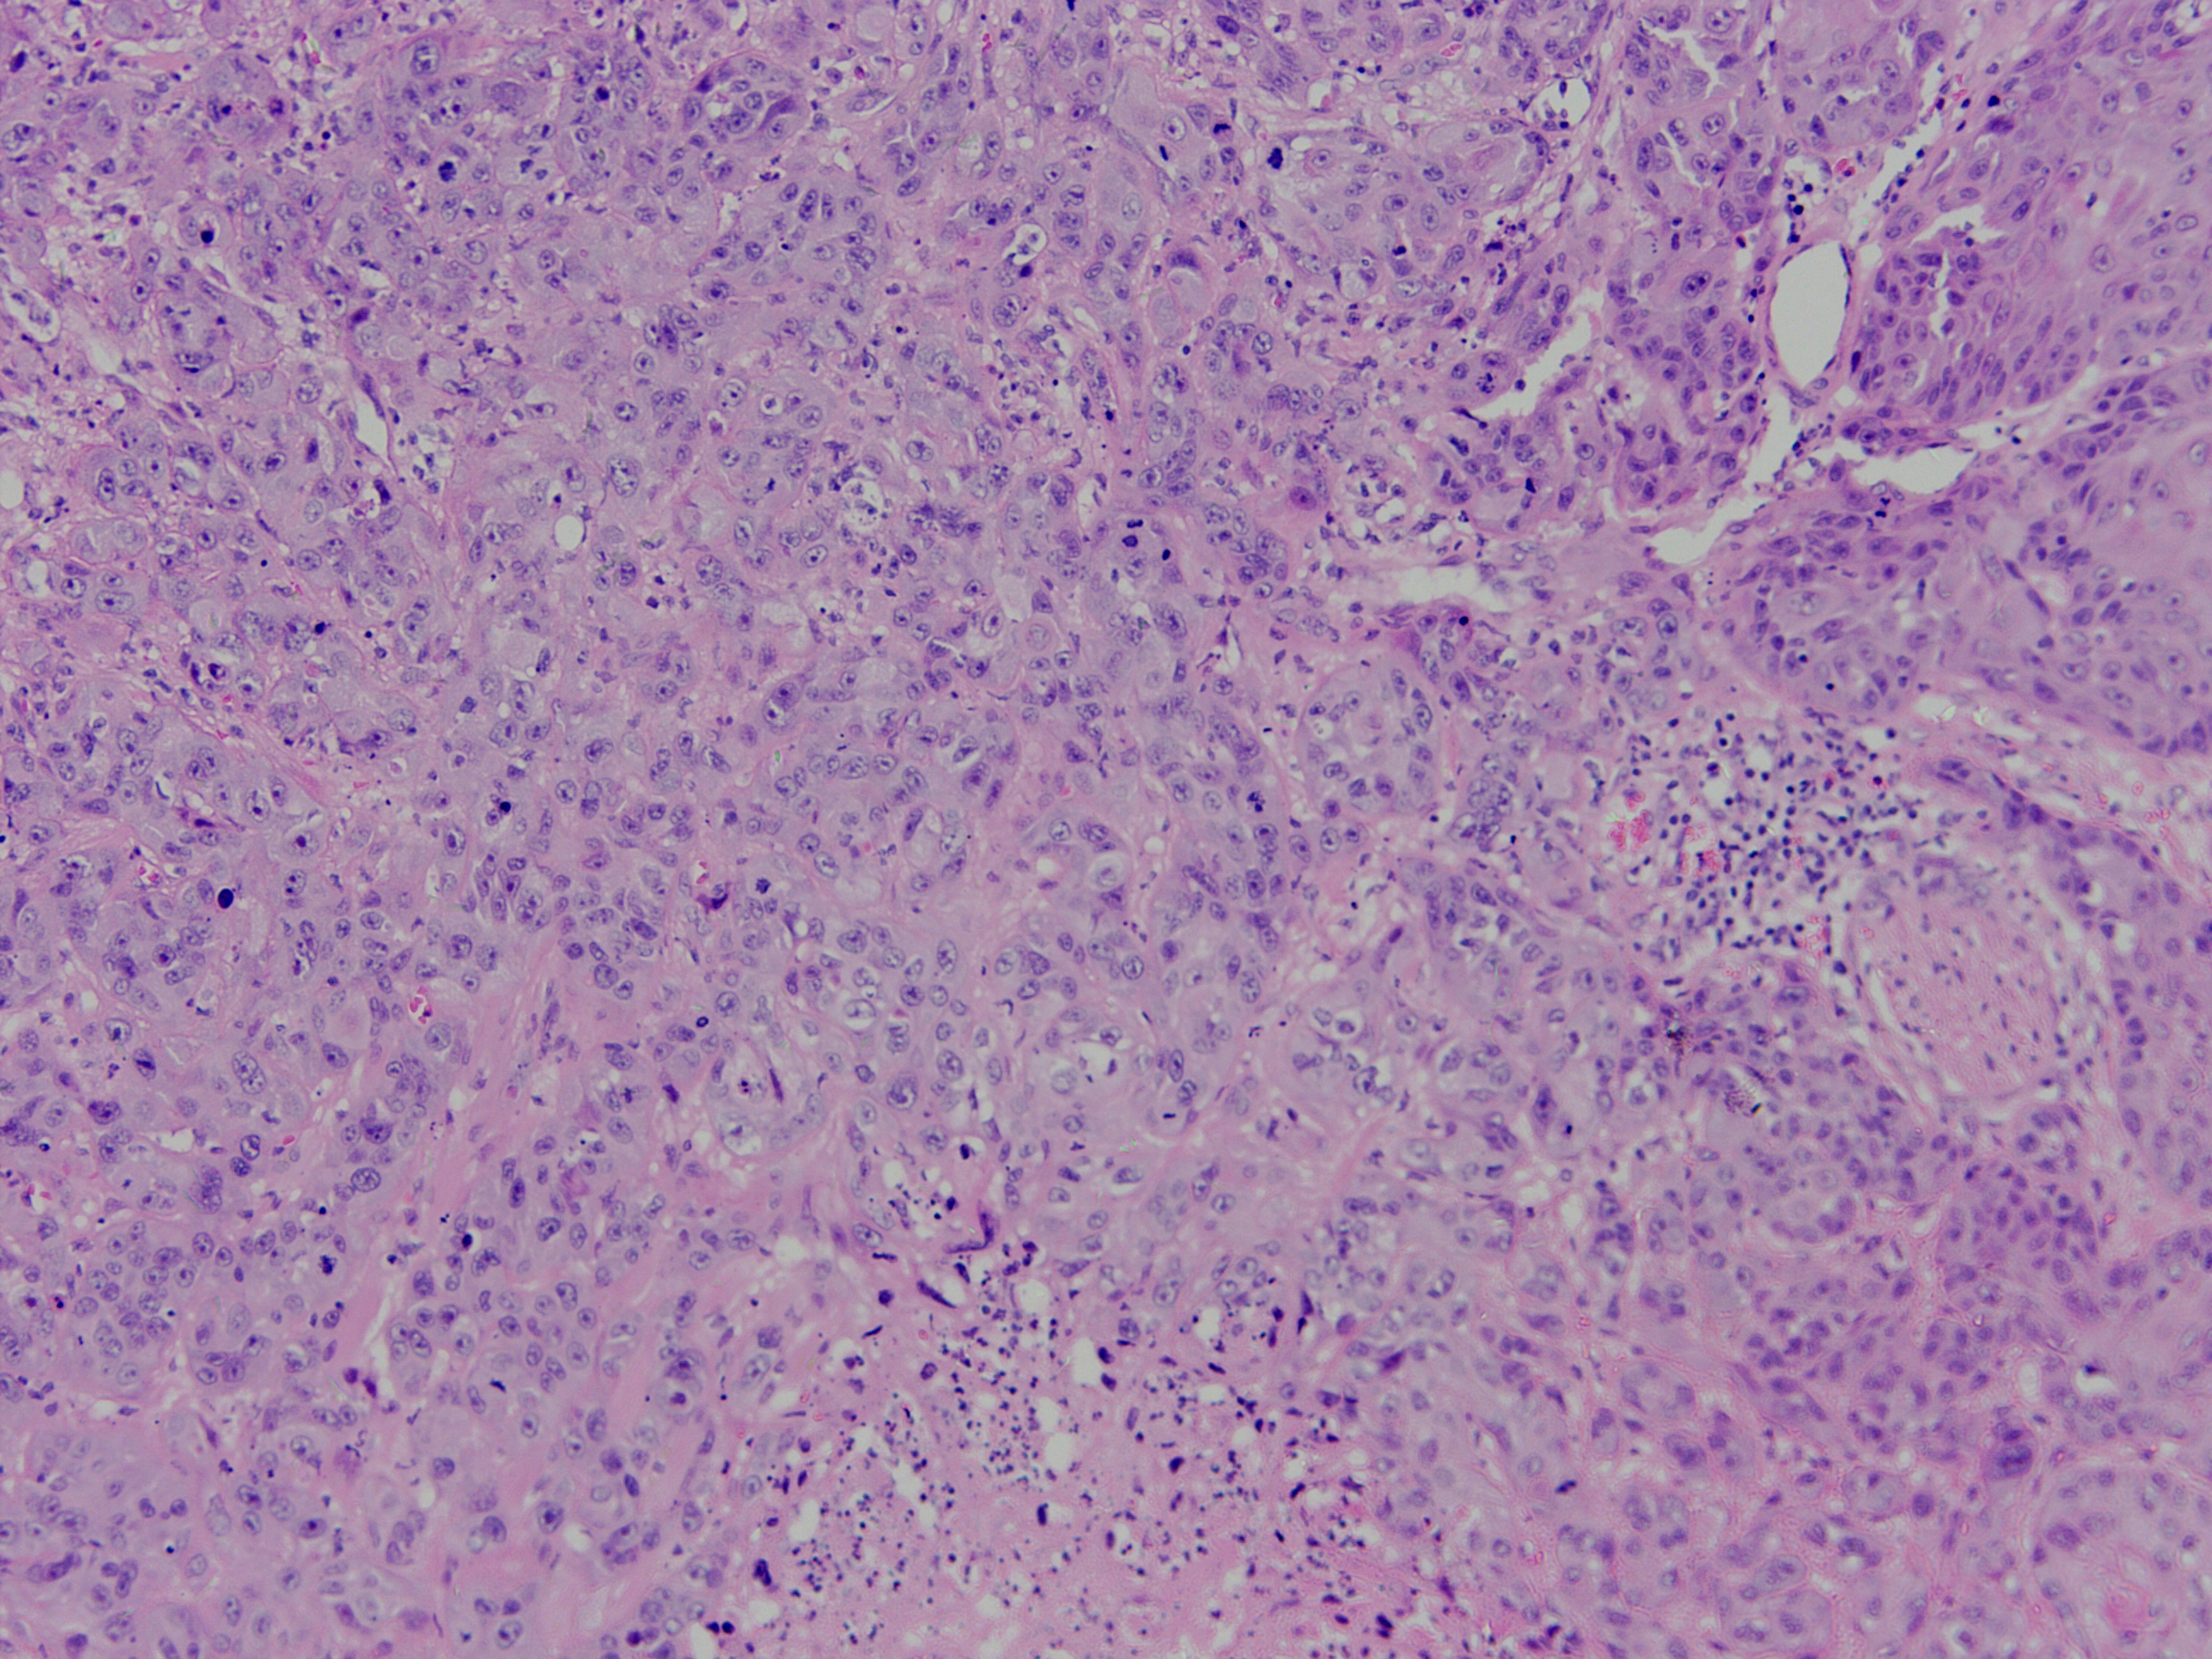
Image 1: H&E stain, original magnification ×100.
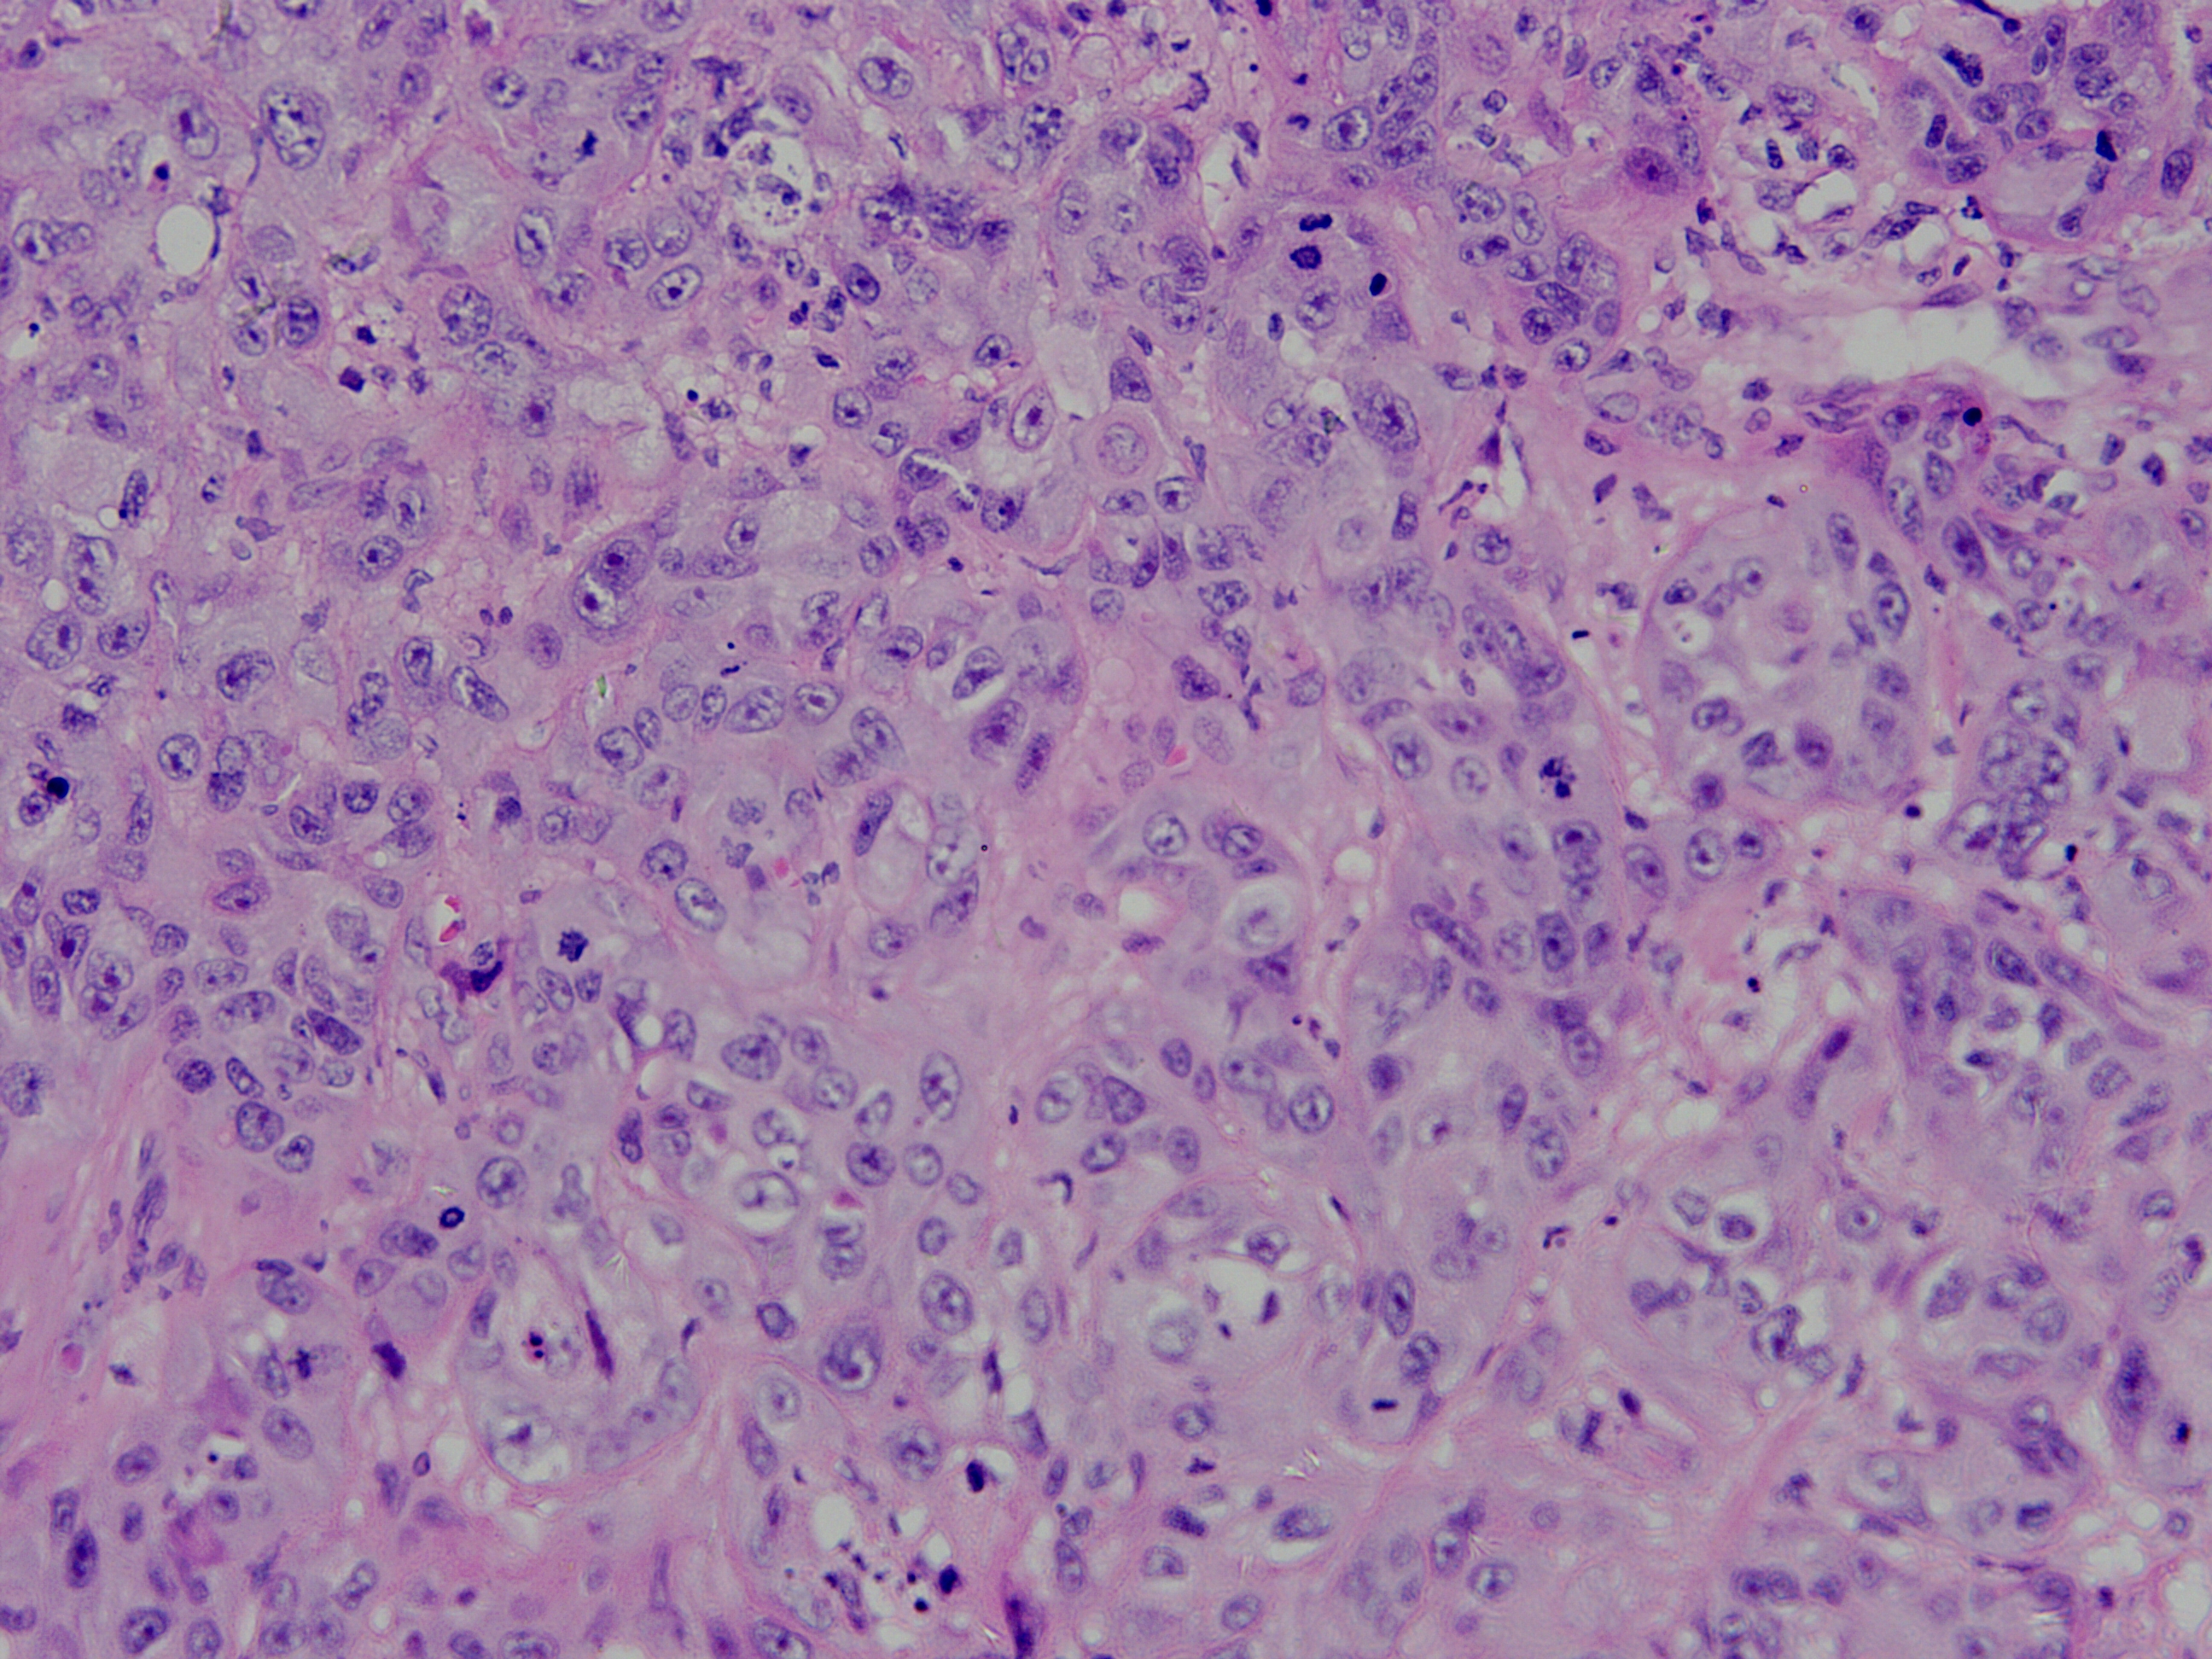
Image 2: H&E stain, original magnification ×200.
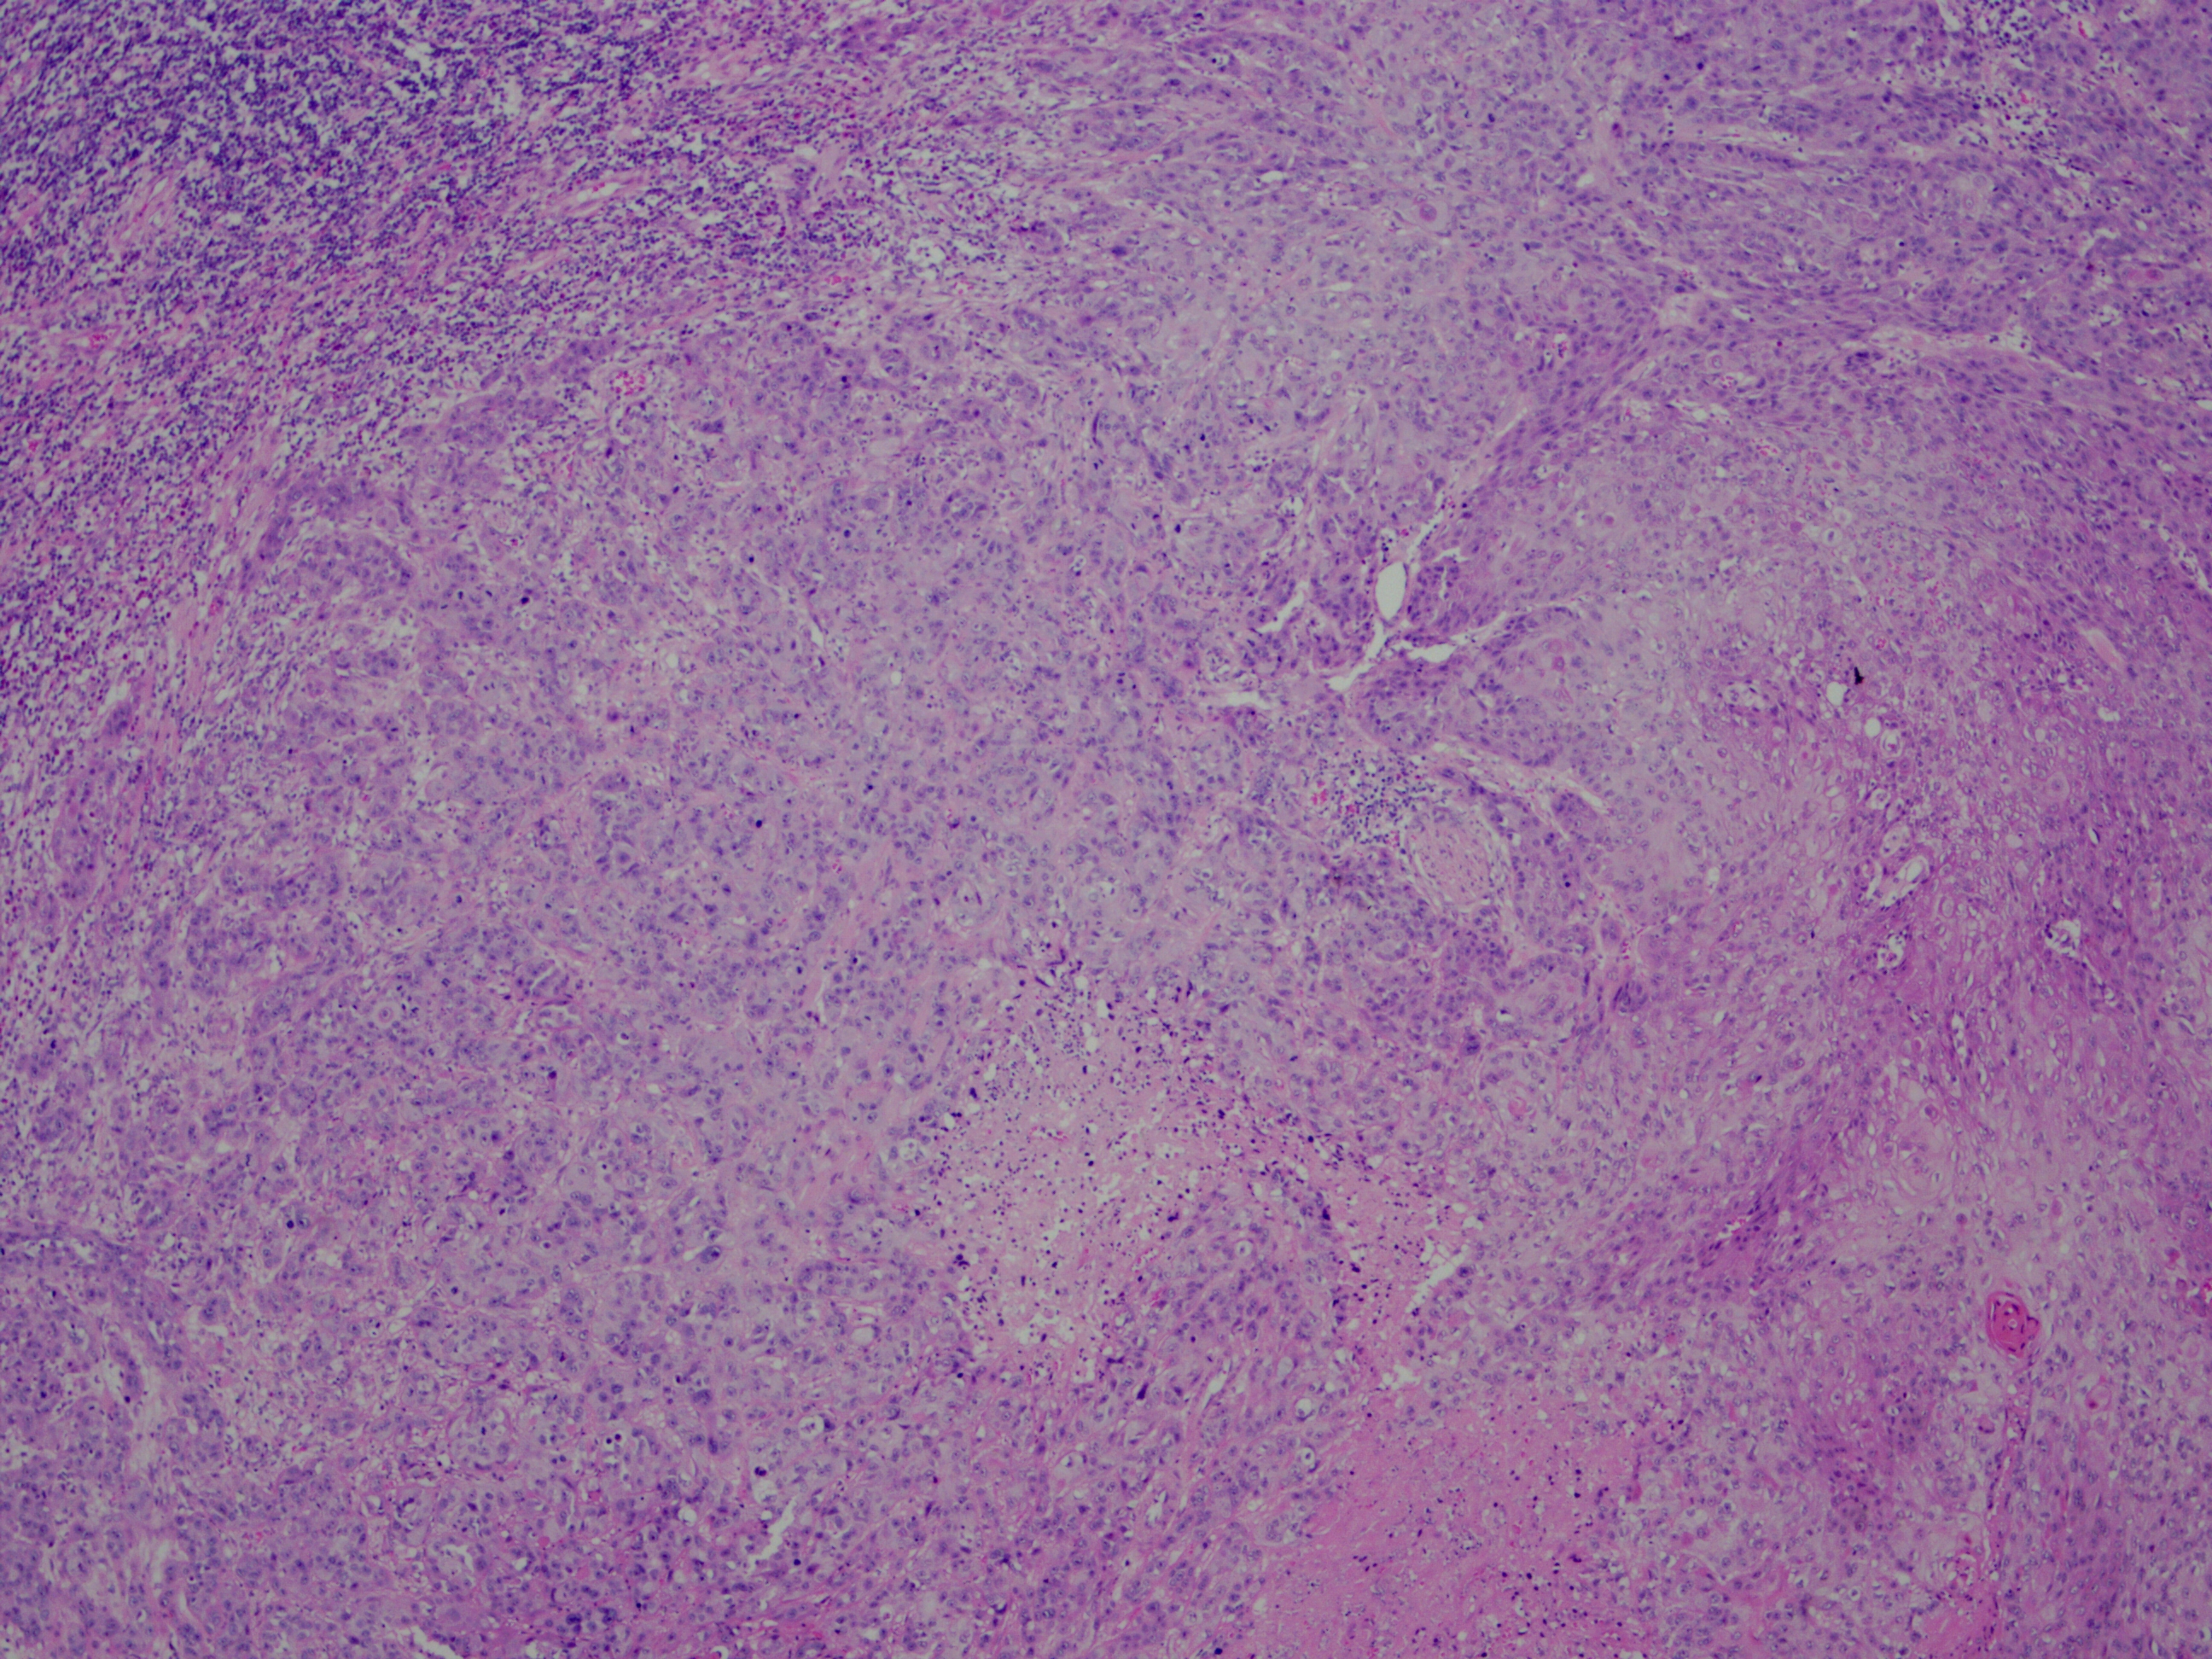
Image 3: H&E stain, original magnification ×40.
Three microscope photos: a lesion removed from the tongue, stained with H&E, showing the central part of the tumor.
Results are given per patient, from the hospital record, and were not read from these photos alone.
The patient's tumor was reported as moderately differentiated squamous cell carcinoma of the tongue. The record shows no intravascular tumor emboli, perineural invasion or lymph node metastasis. The surgical margin was negative.